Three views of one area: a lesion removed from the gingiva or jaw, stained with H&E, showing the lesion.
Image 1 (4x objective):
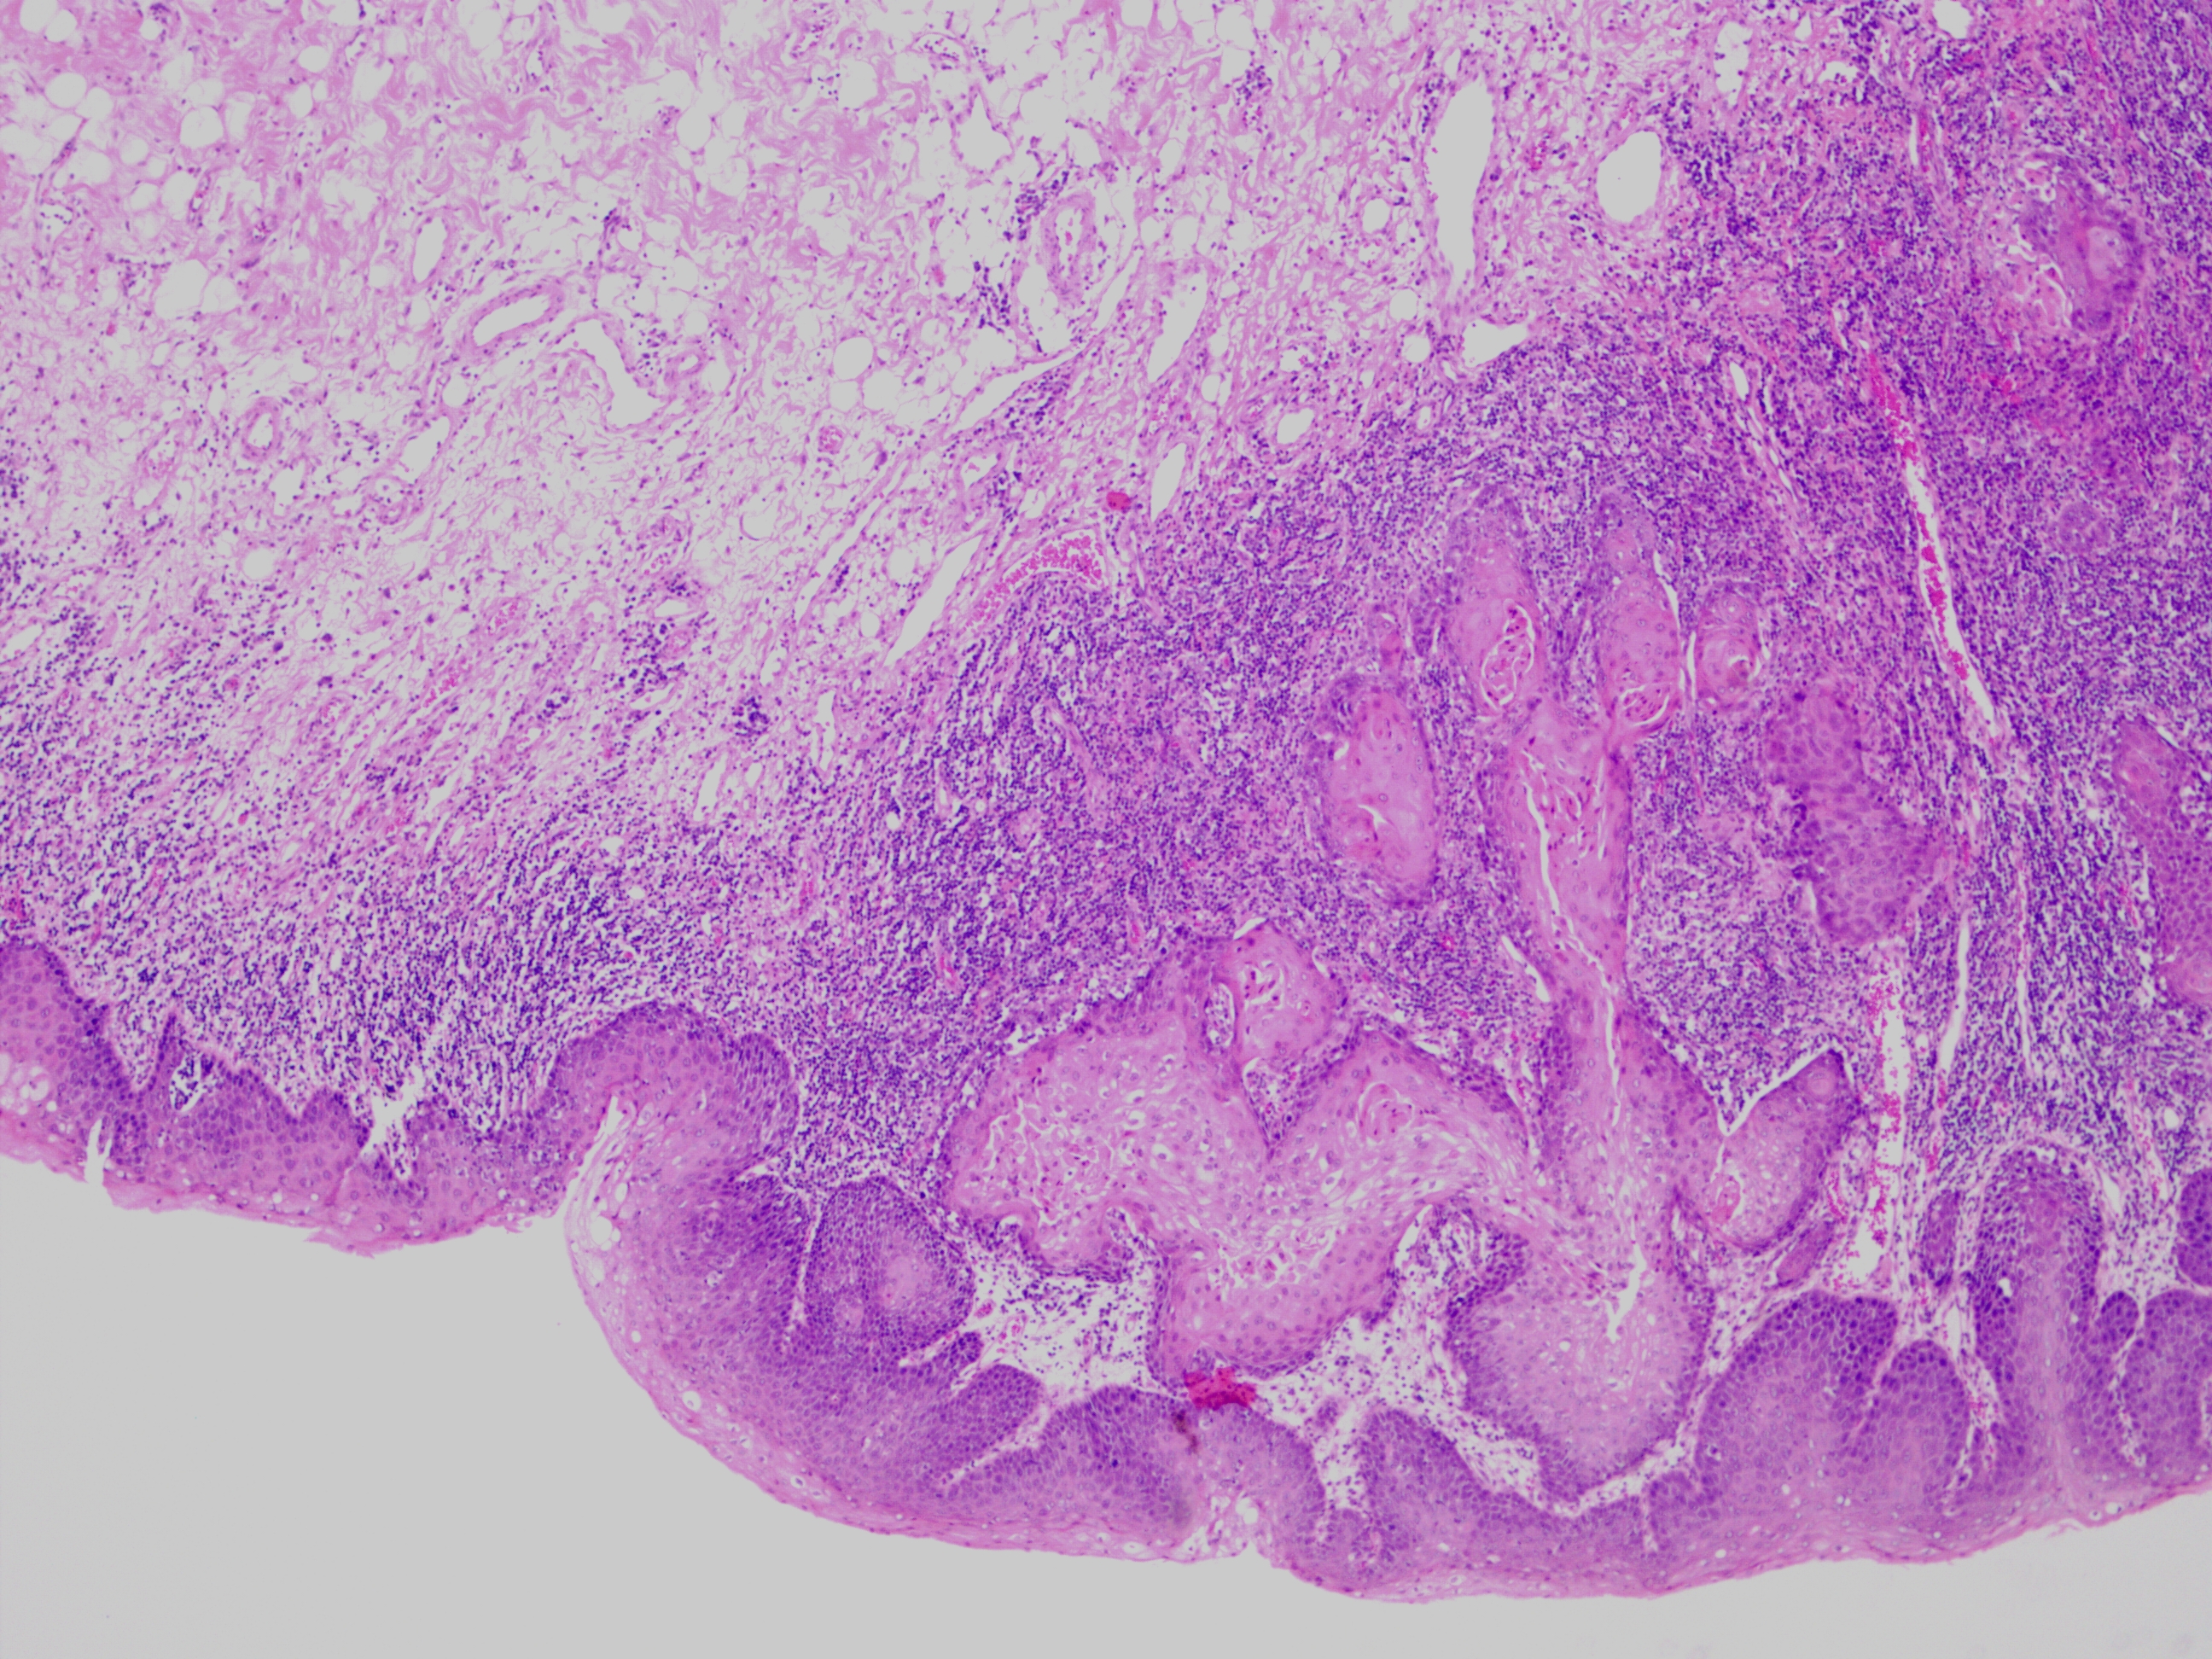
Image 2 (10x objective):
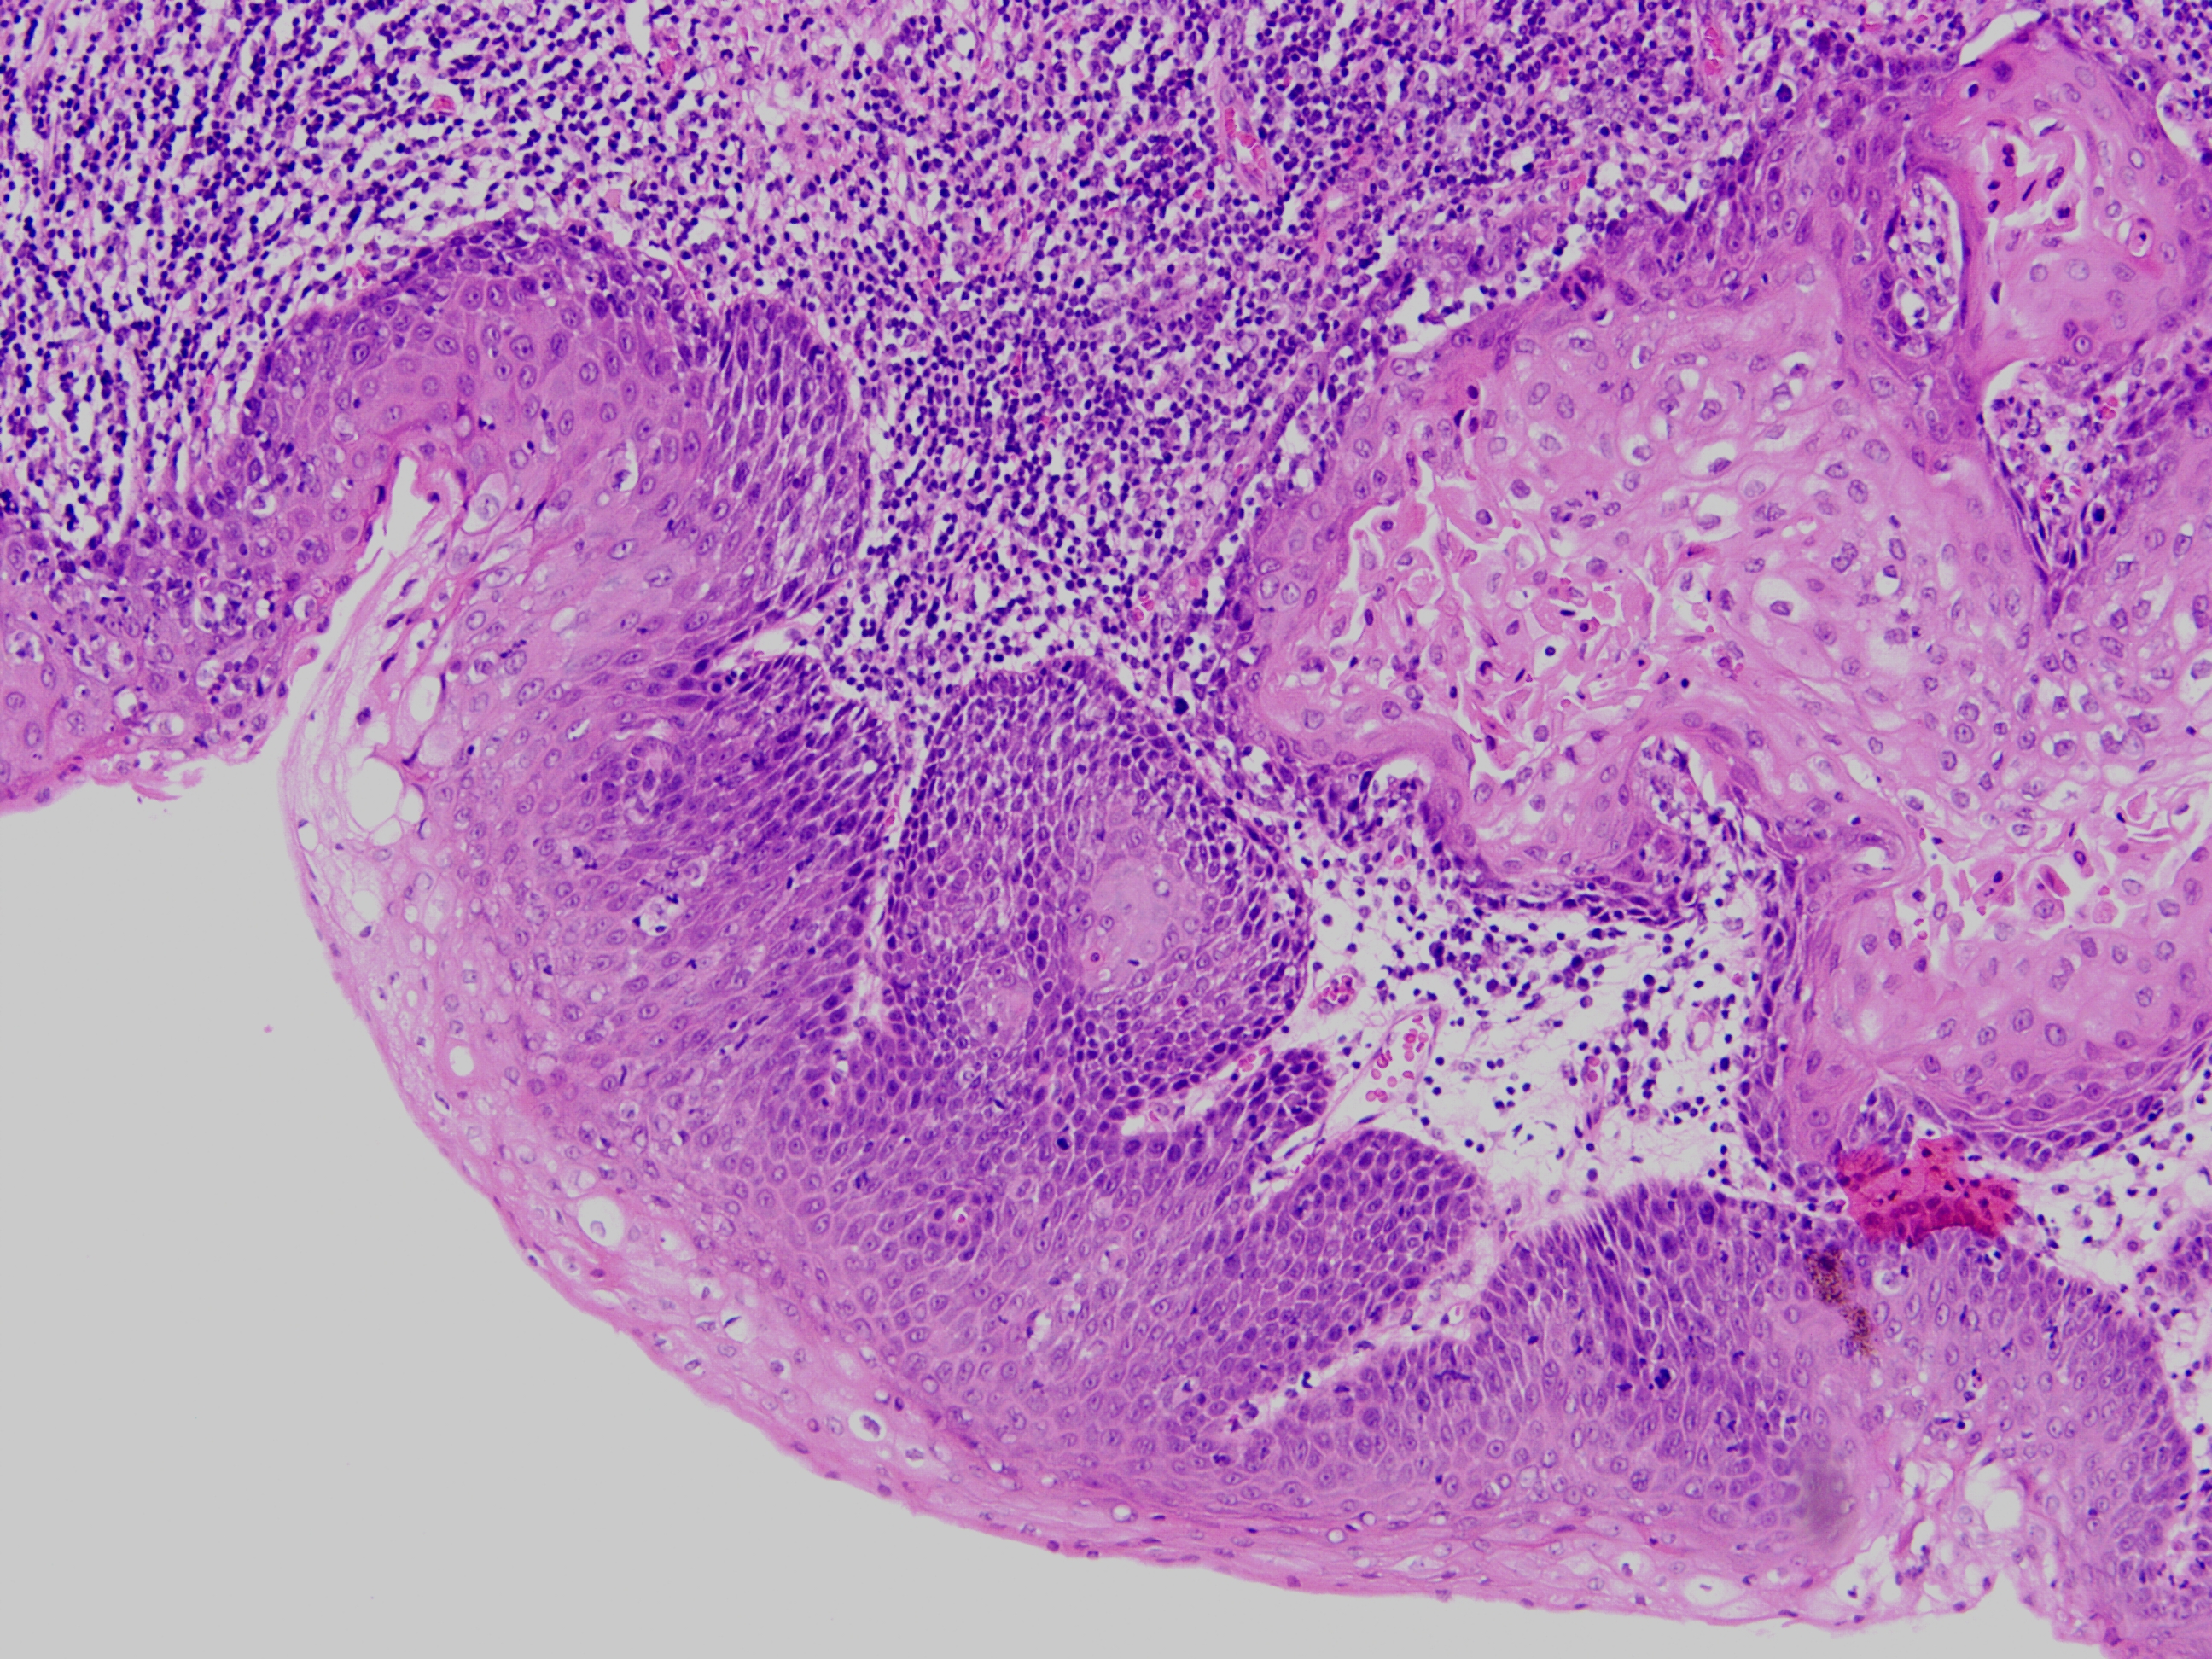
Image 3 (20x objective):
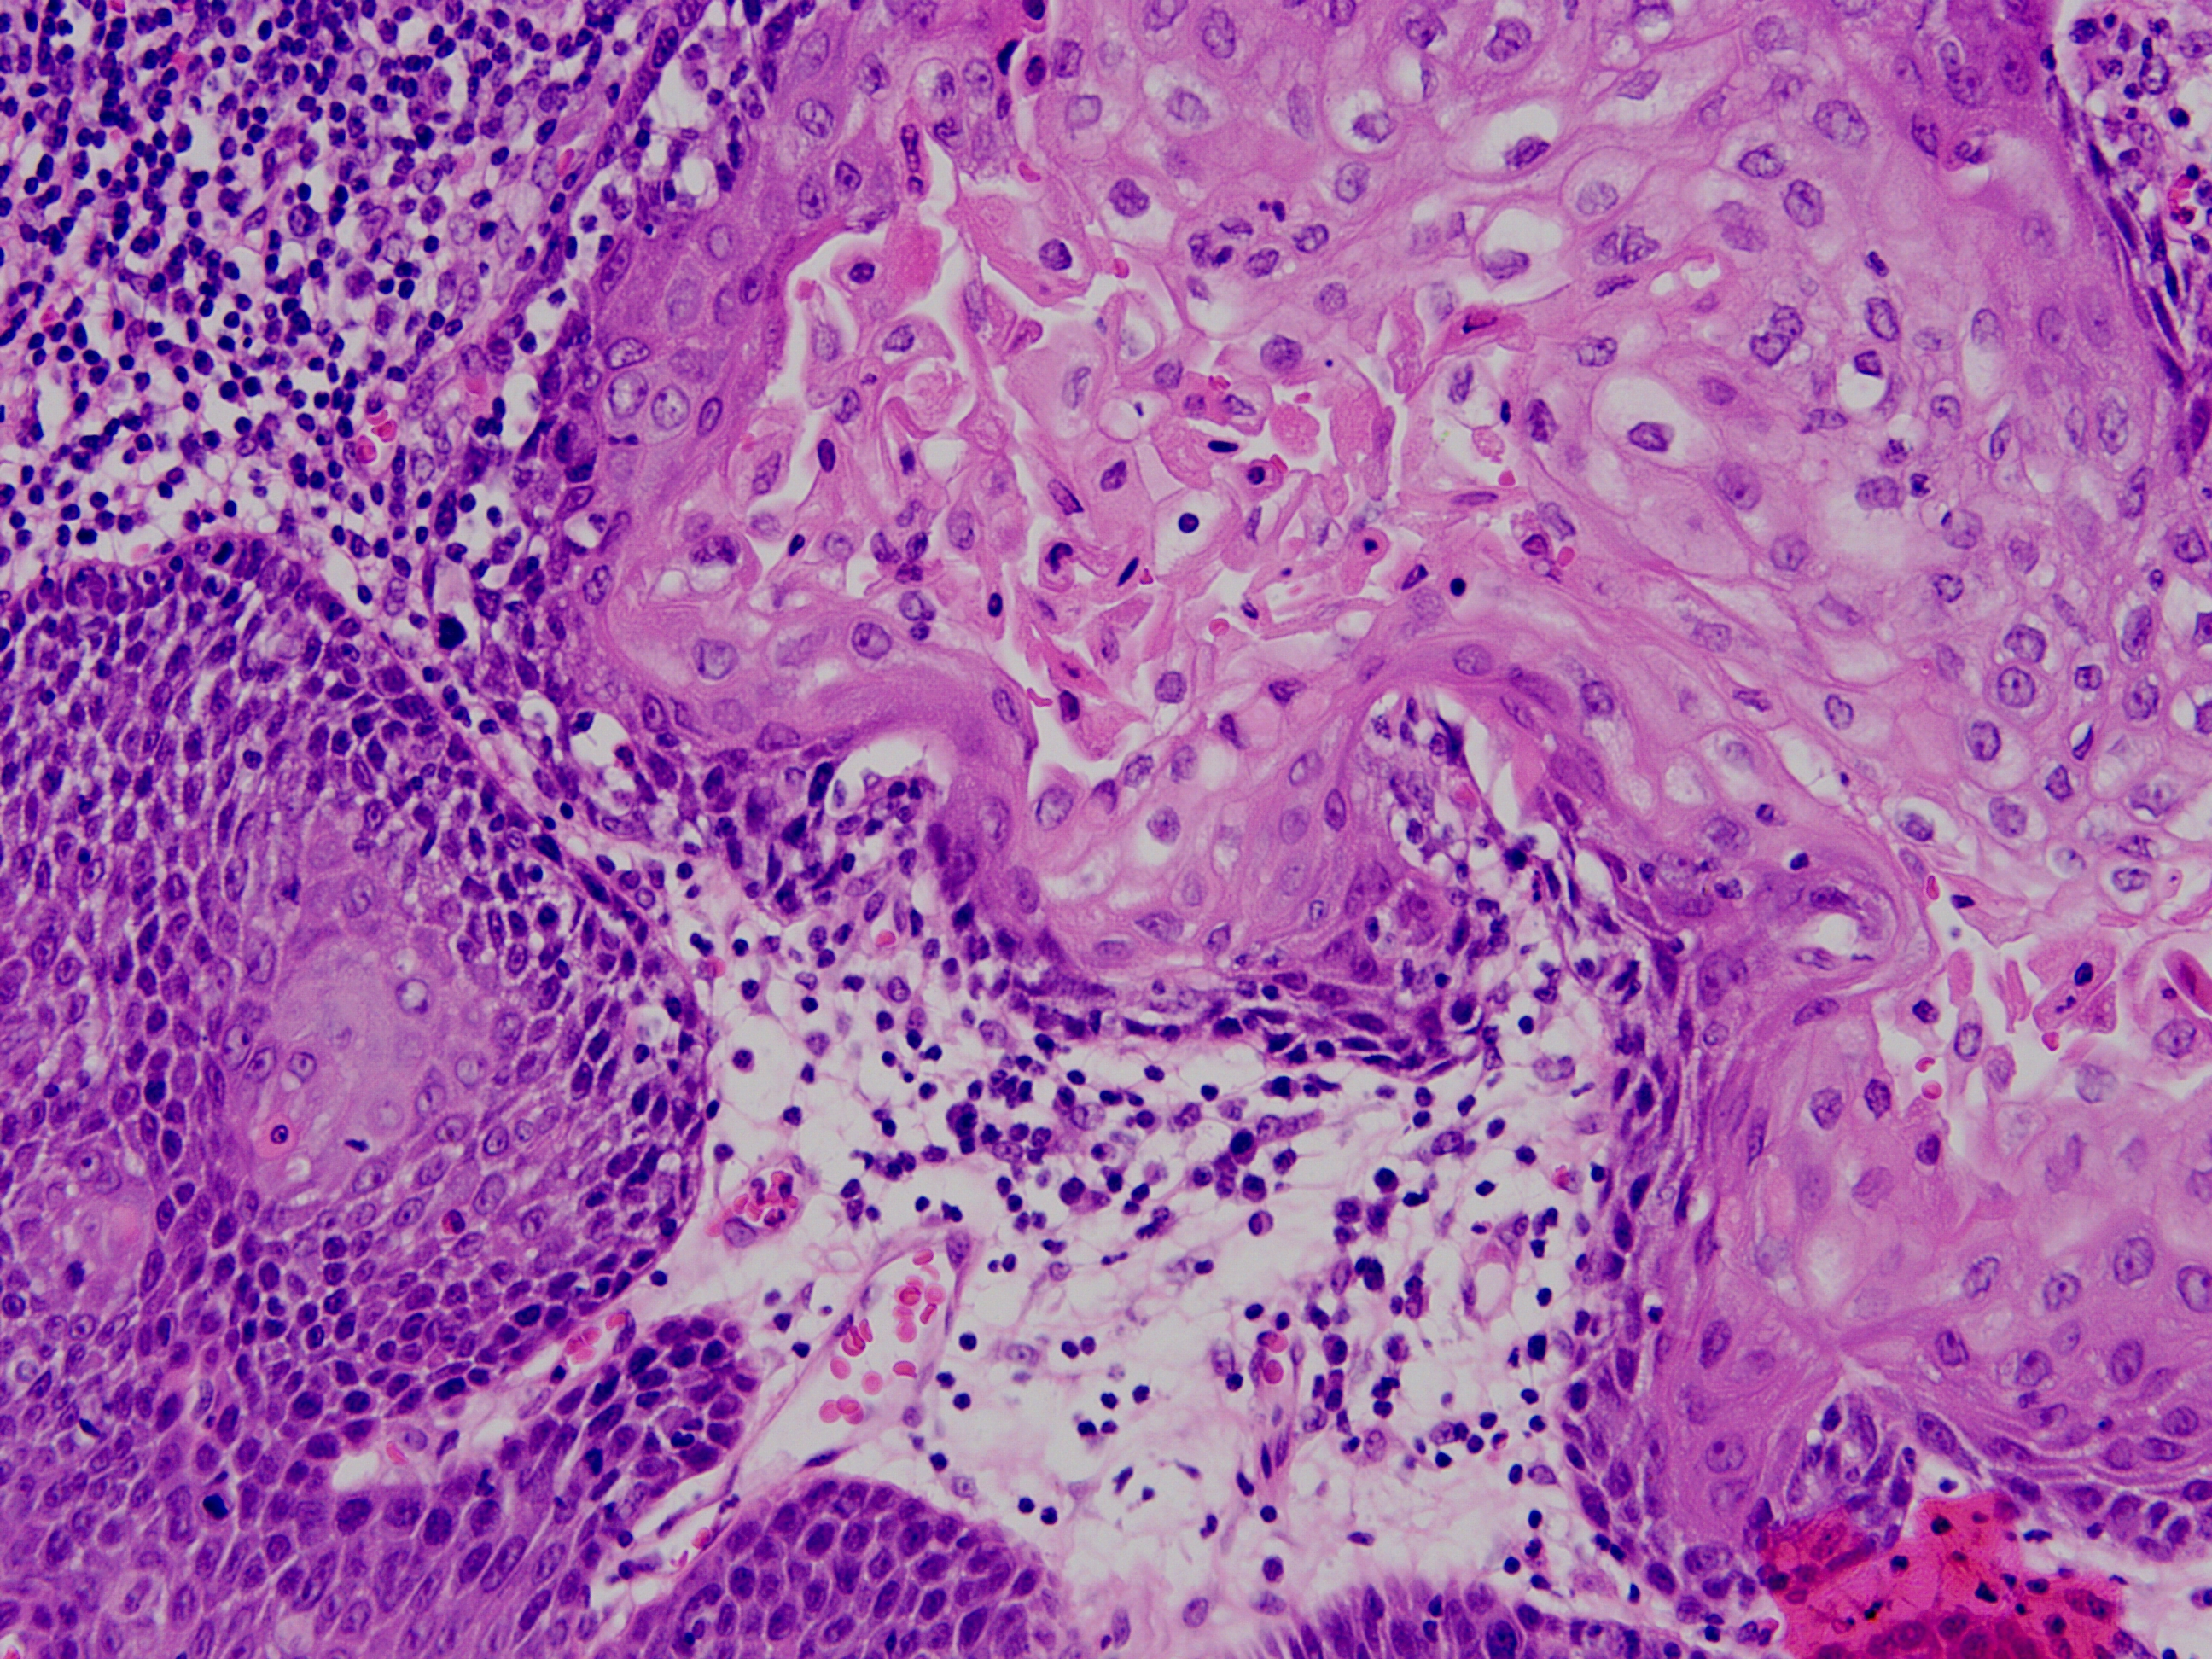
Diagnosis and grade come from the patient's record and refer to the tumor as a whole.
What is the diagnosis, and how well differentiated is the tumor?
Well differentiated oral squamous cell carcinoma.